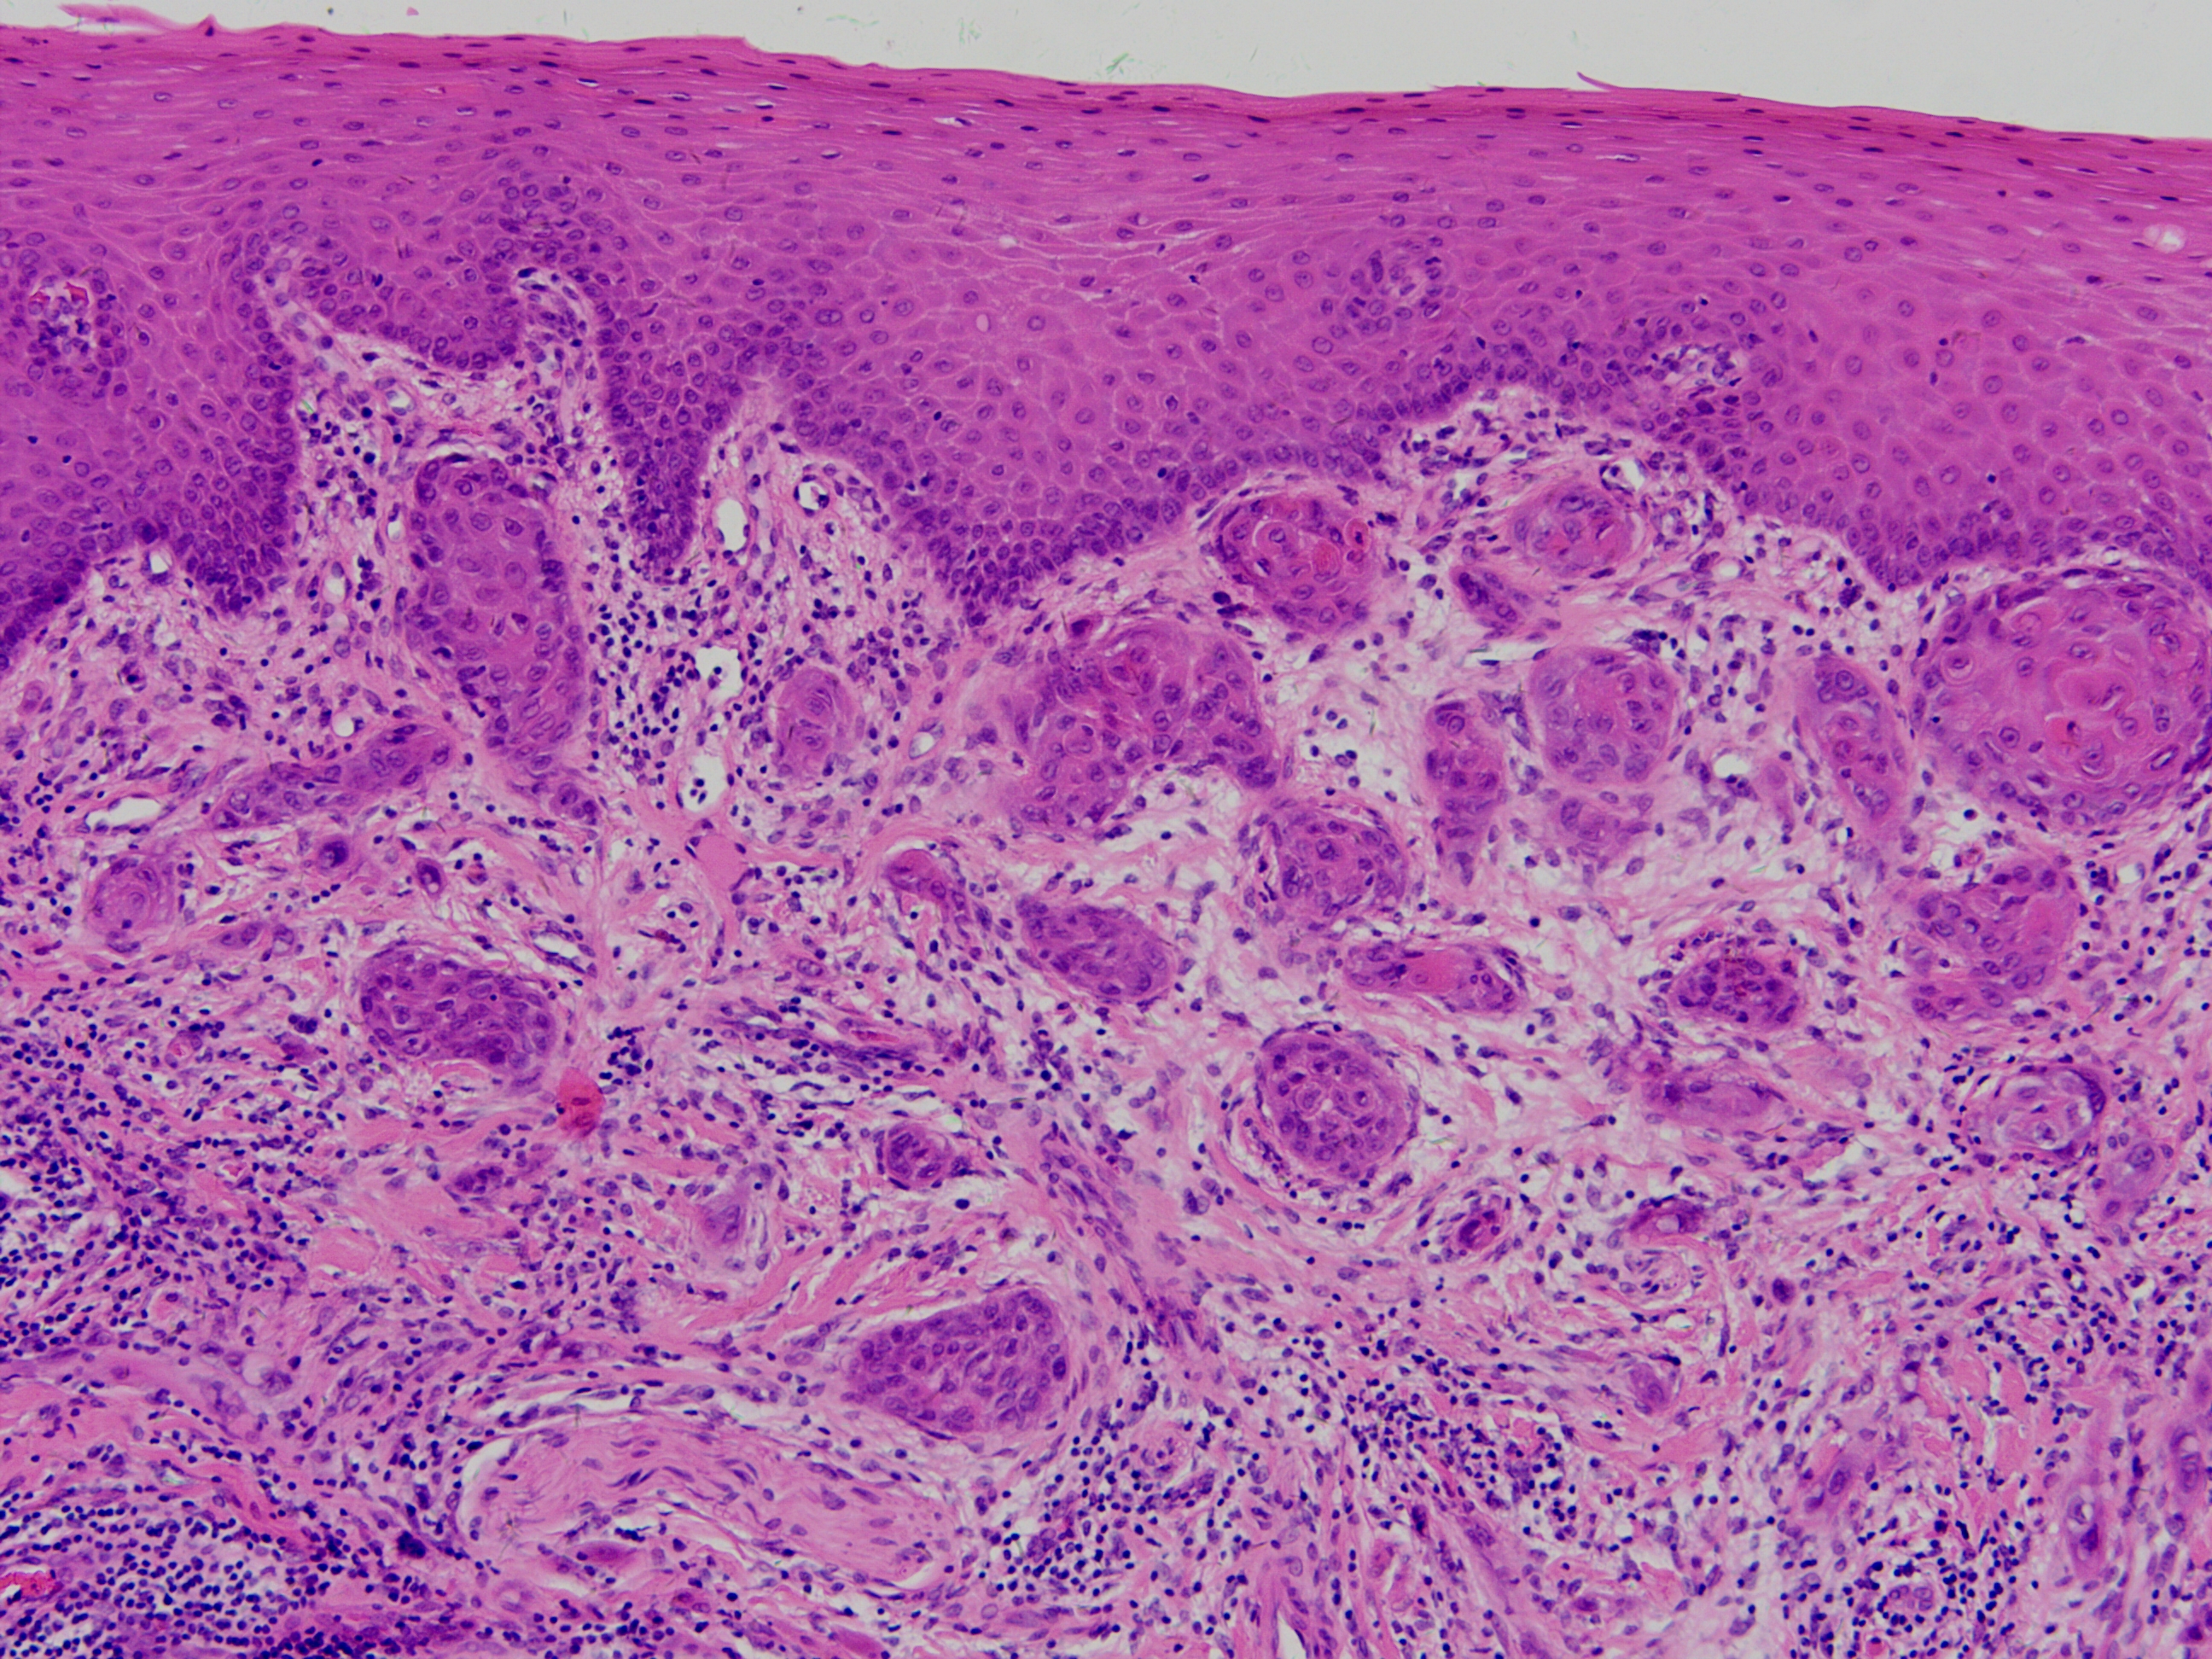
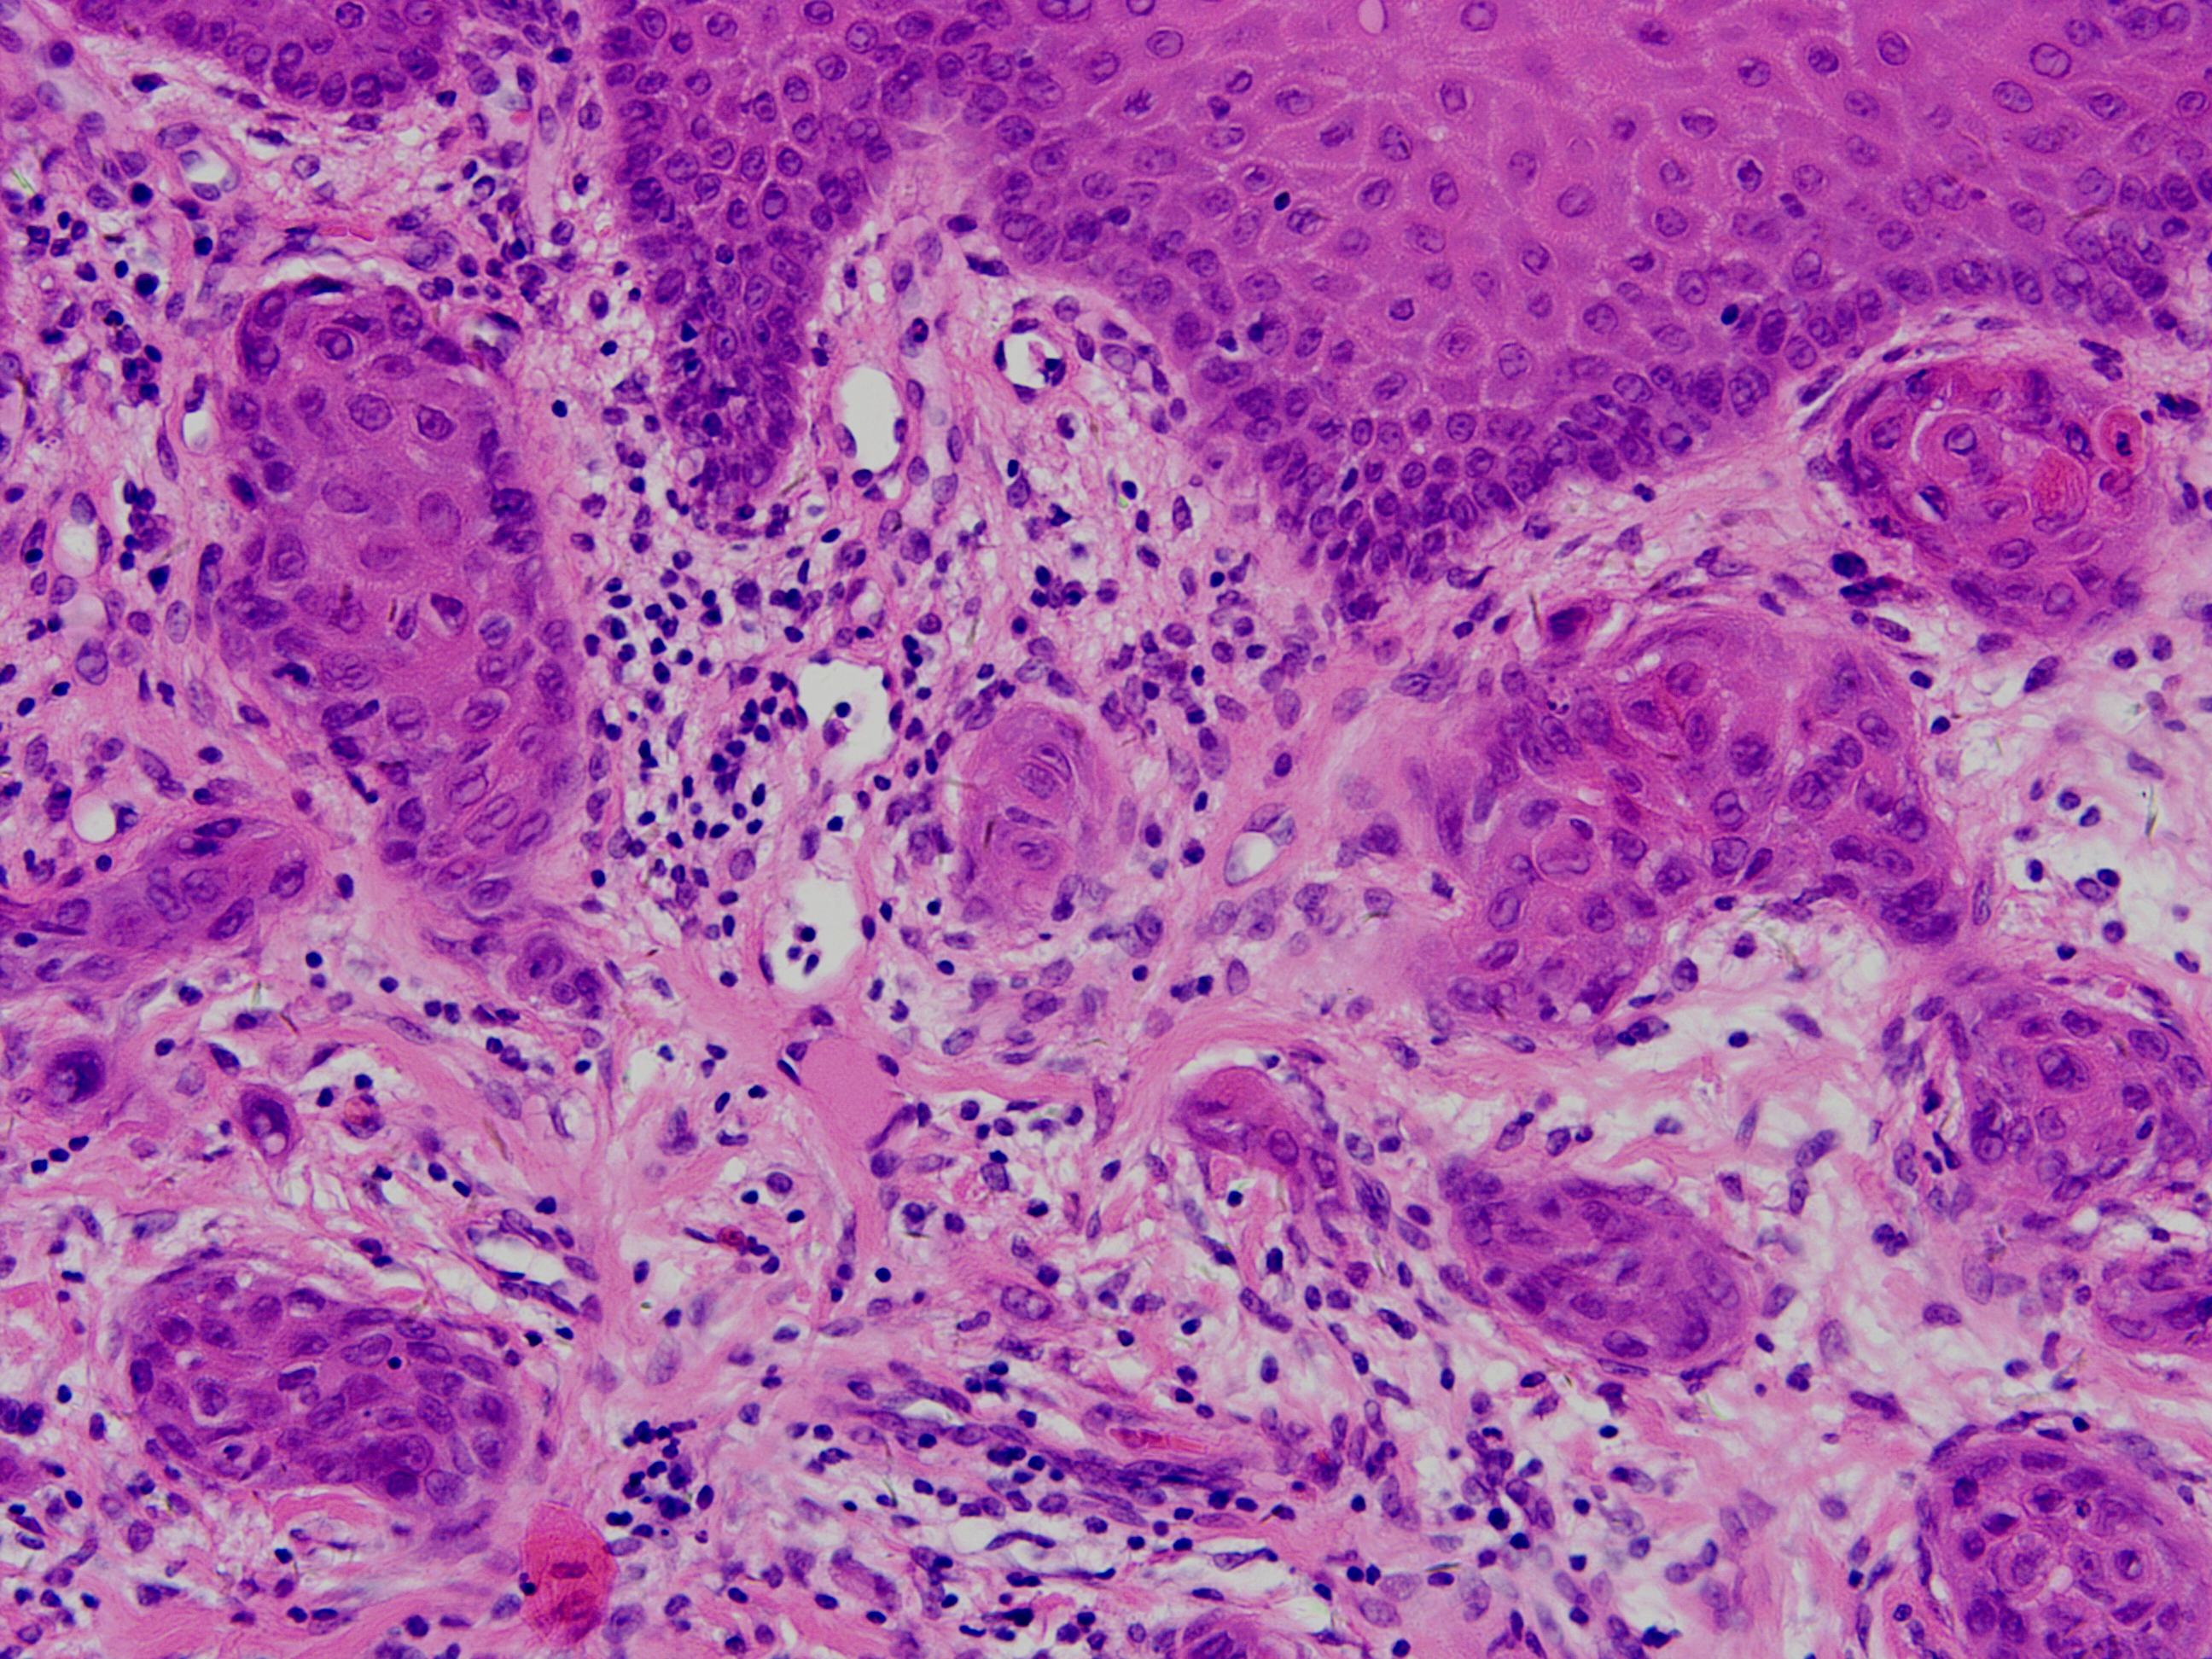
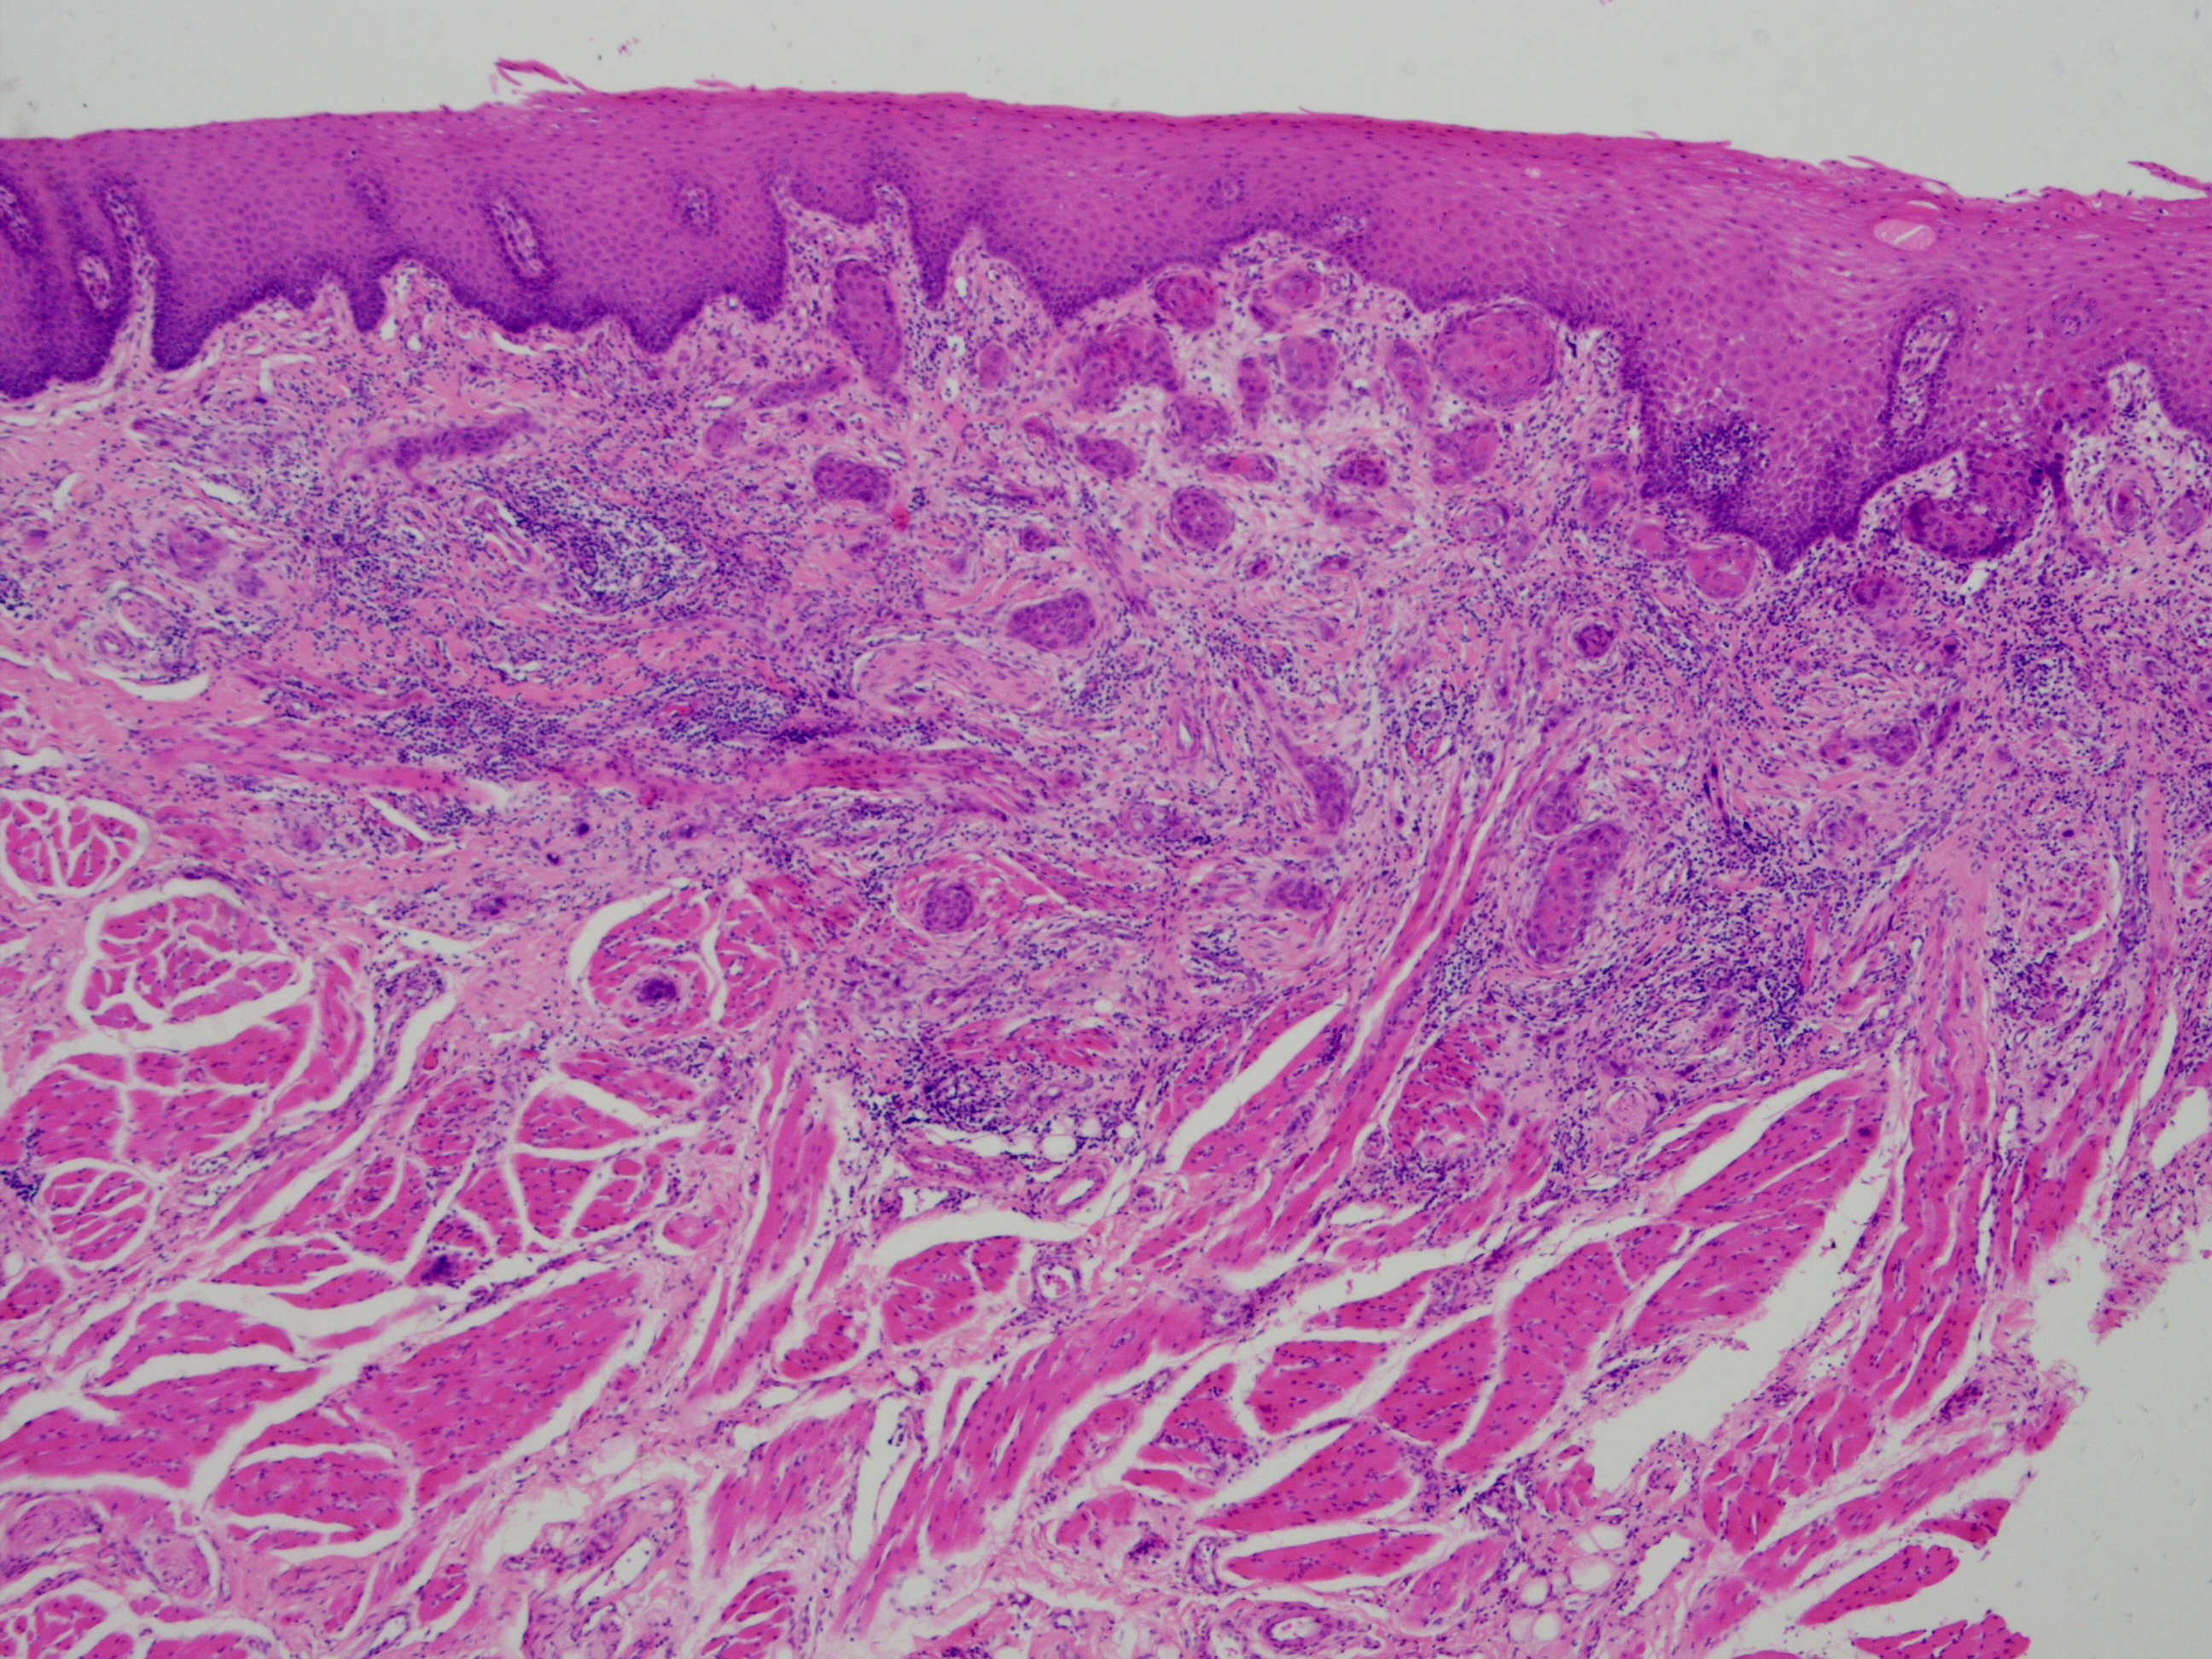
Hematoxylin and eosin section from the tongue, with the lesion photographed through the microscope at total magnifications of 100×, 200× and 40×, in that order.
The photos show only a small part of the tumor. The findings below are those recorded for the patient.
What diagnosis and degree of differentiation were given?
Moderately differentiated oral squamous cell carcinoma.
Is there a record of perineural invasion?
Yes.
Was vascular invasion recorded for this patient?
No, none was recorded.
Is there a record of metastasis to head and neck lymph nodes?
No, none was recorded.
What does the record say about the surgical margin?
Clear of tumor.